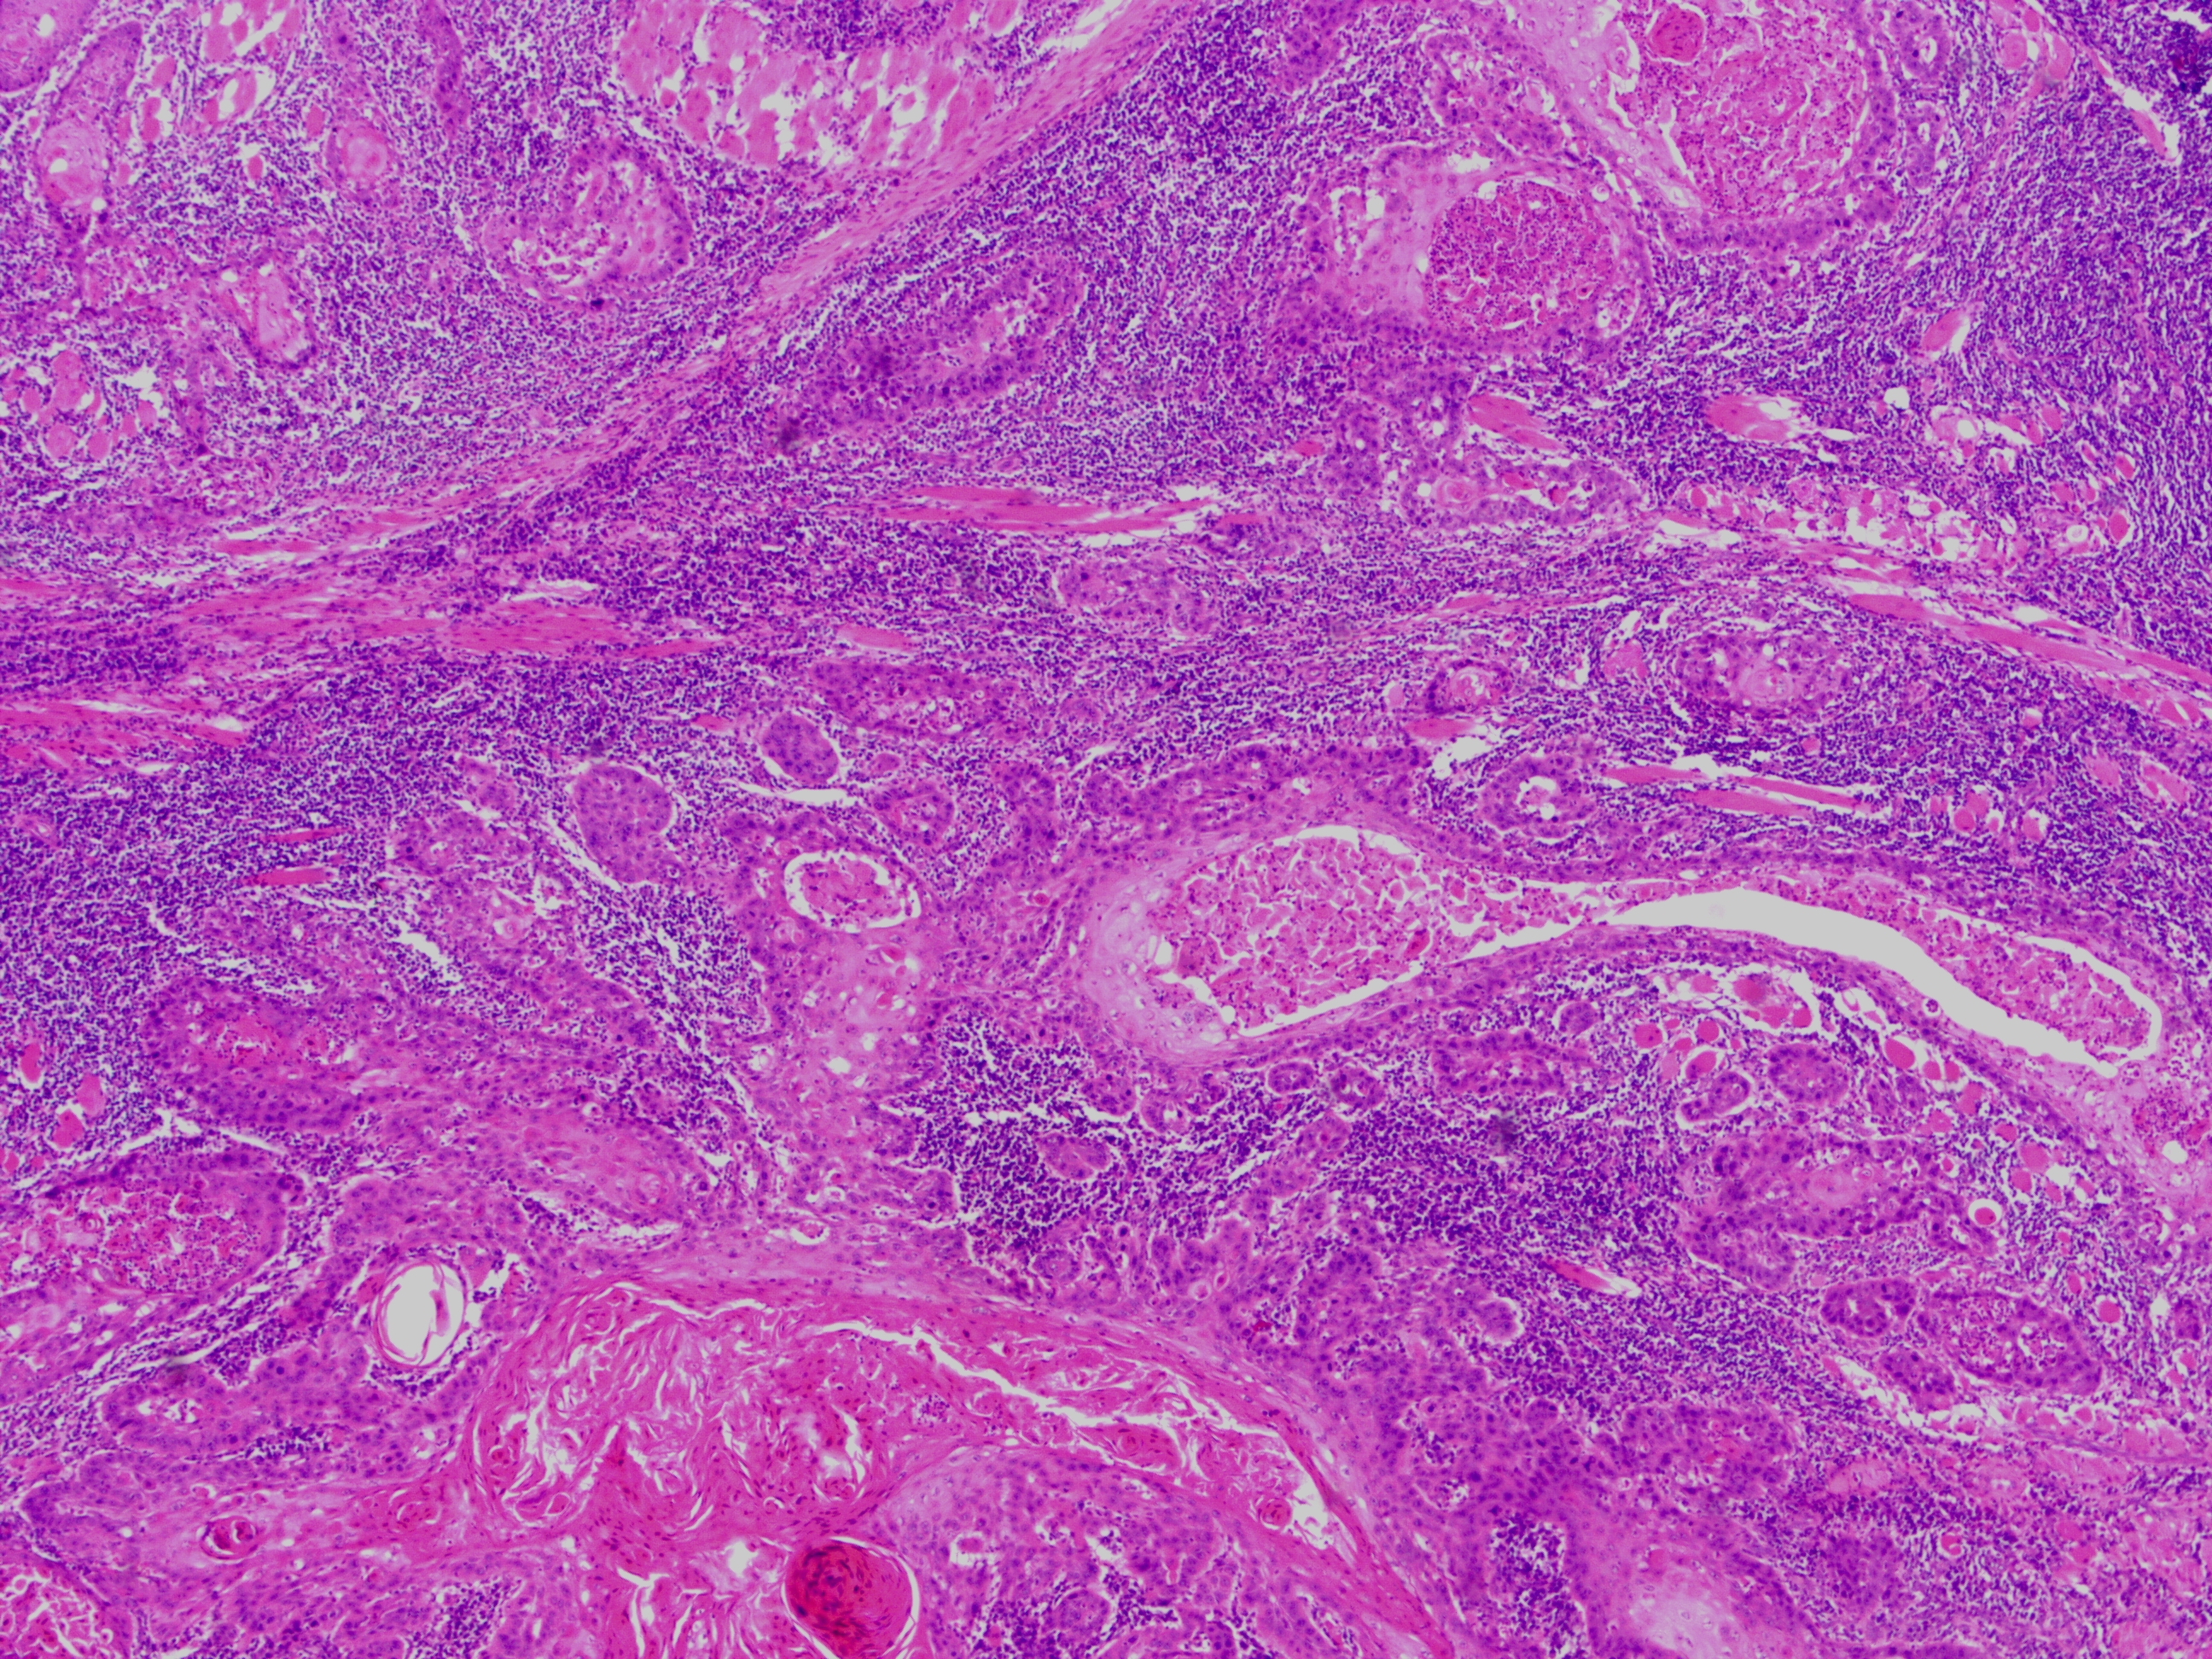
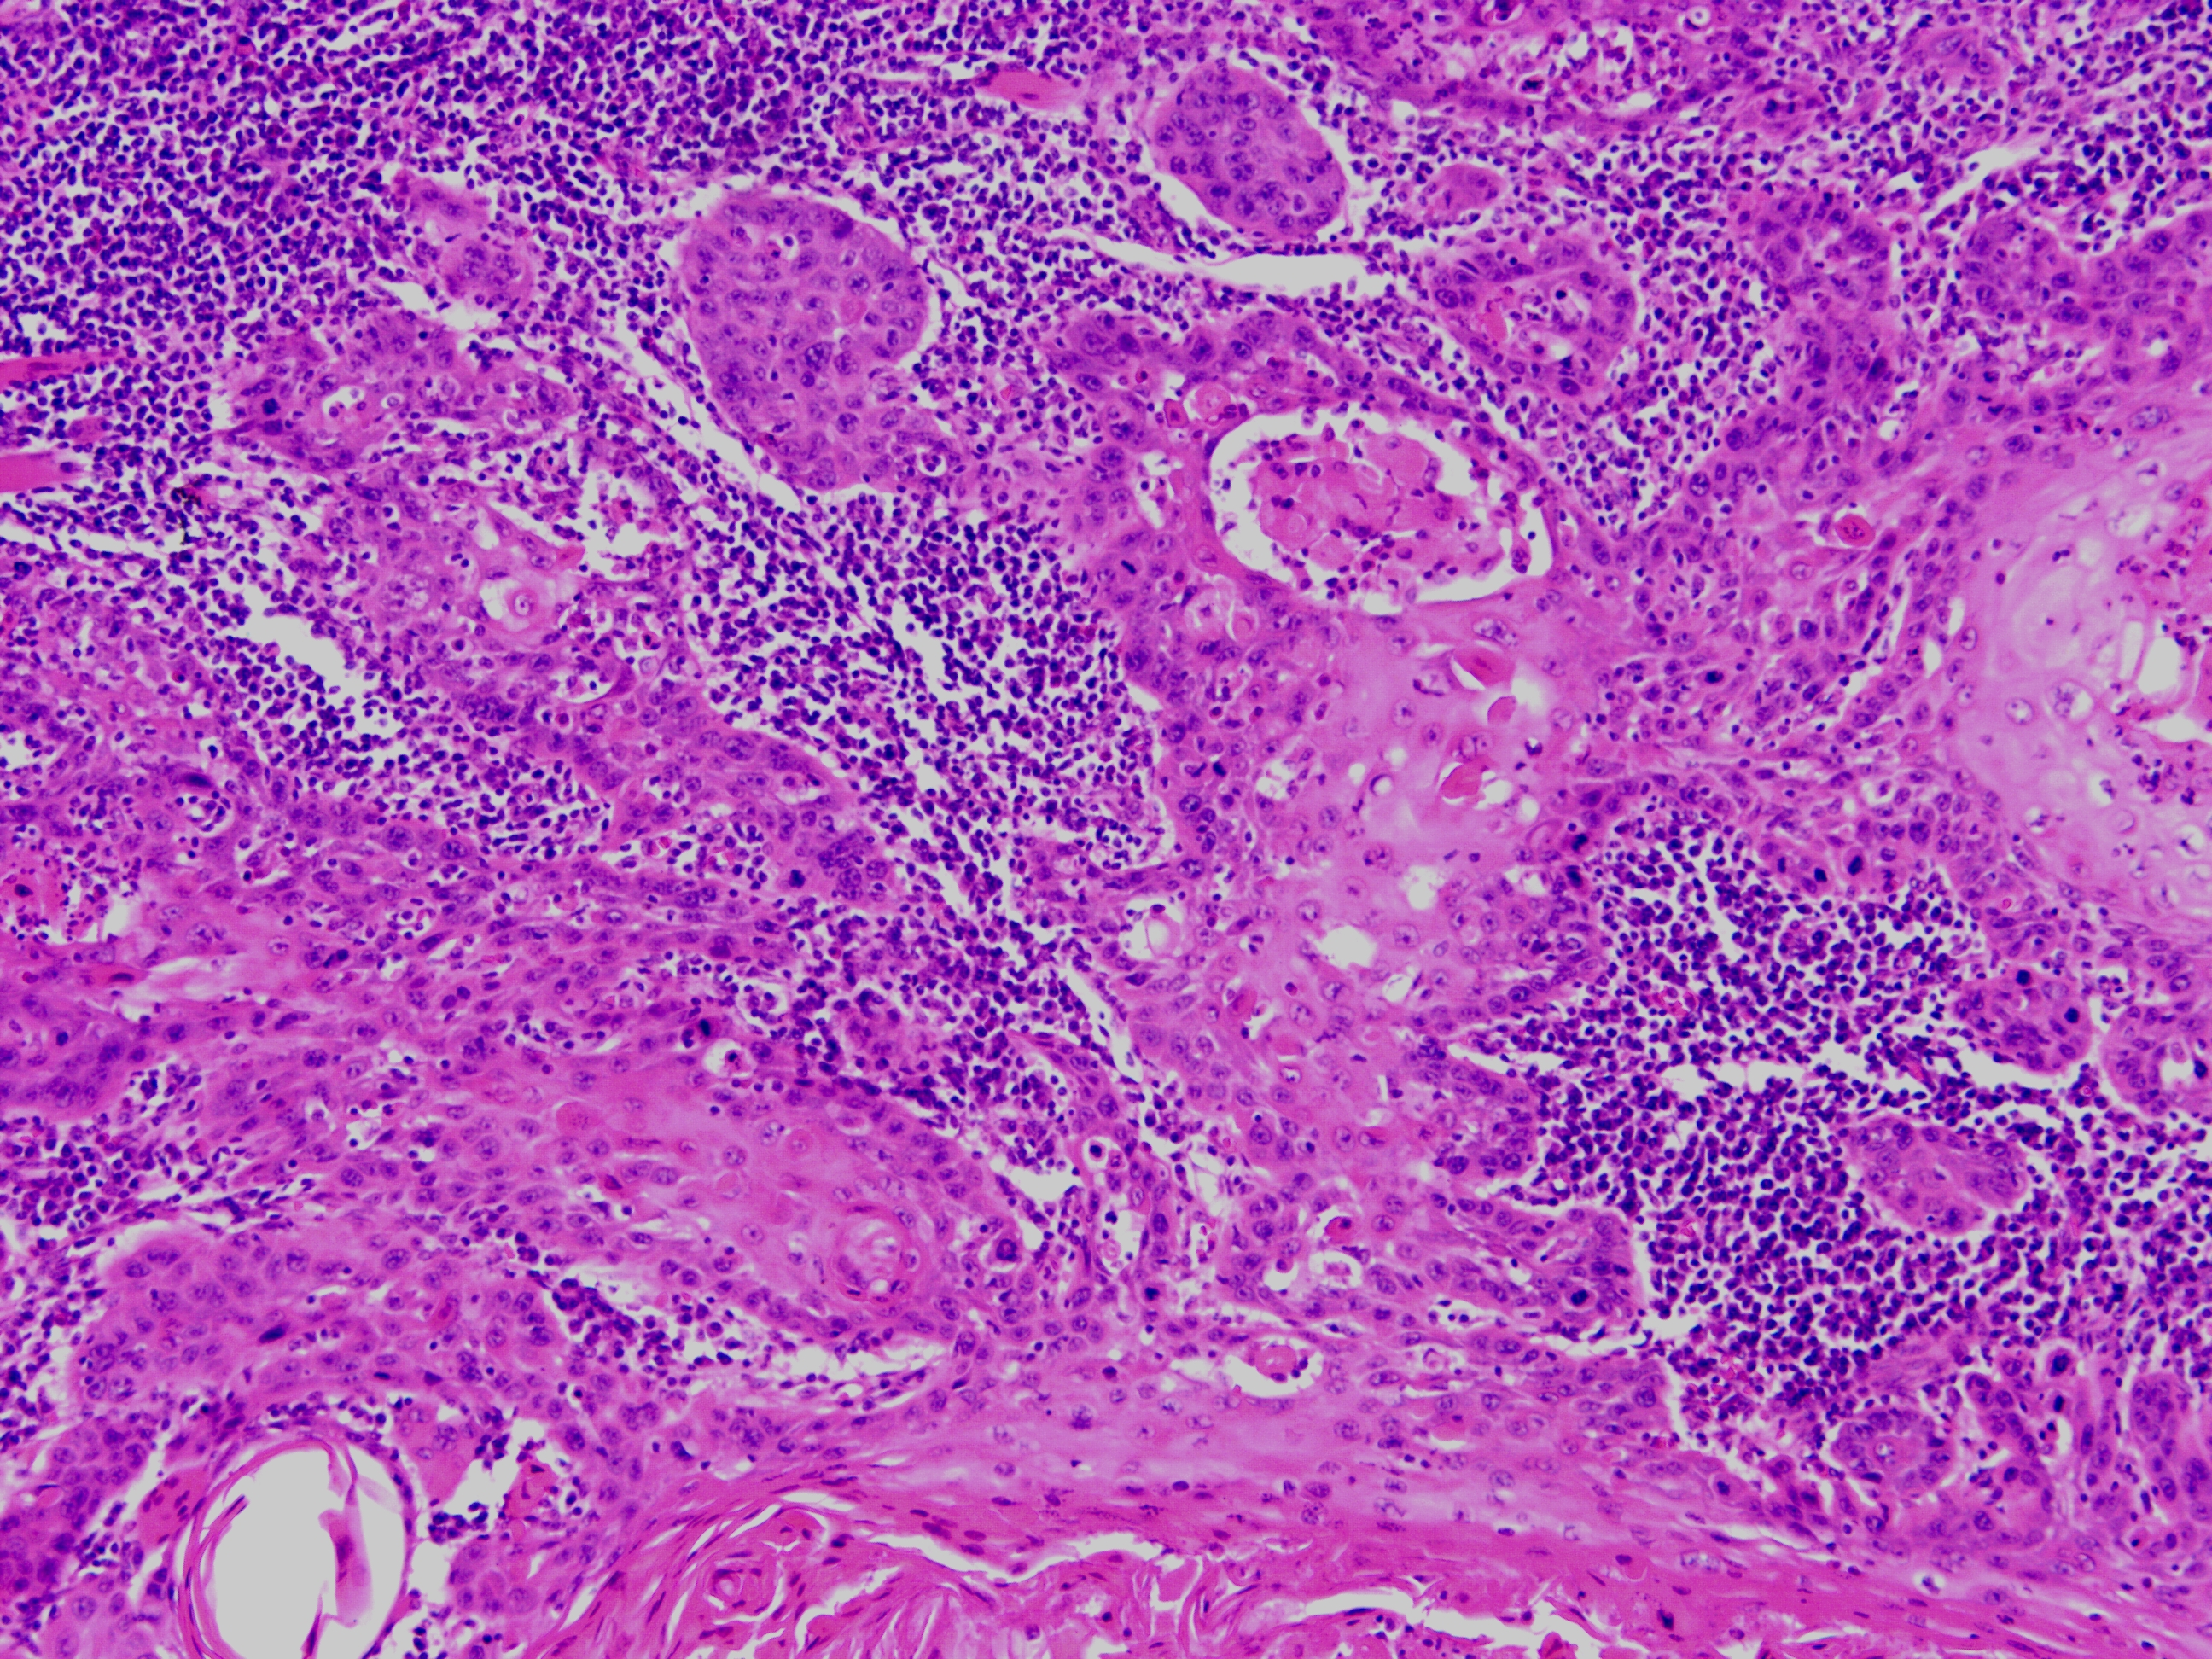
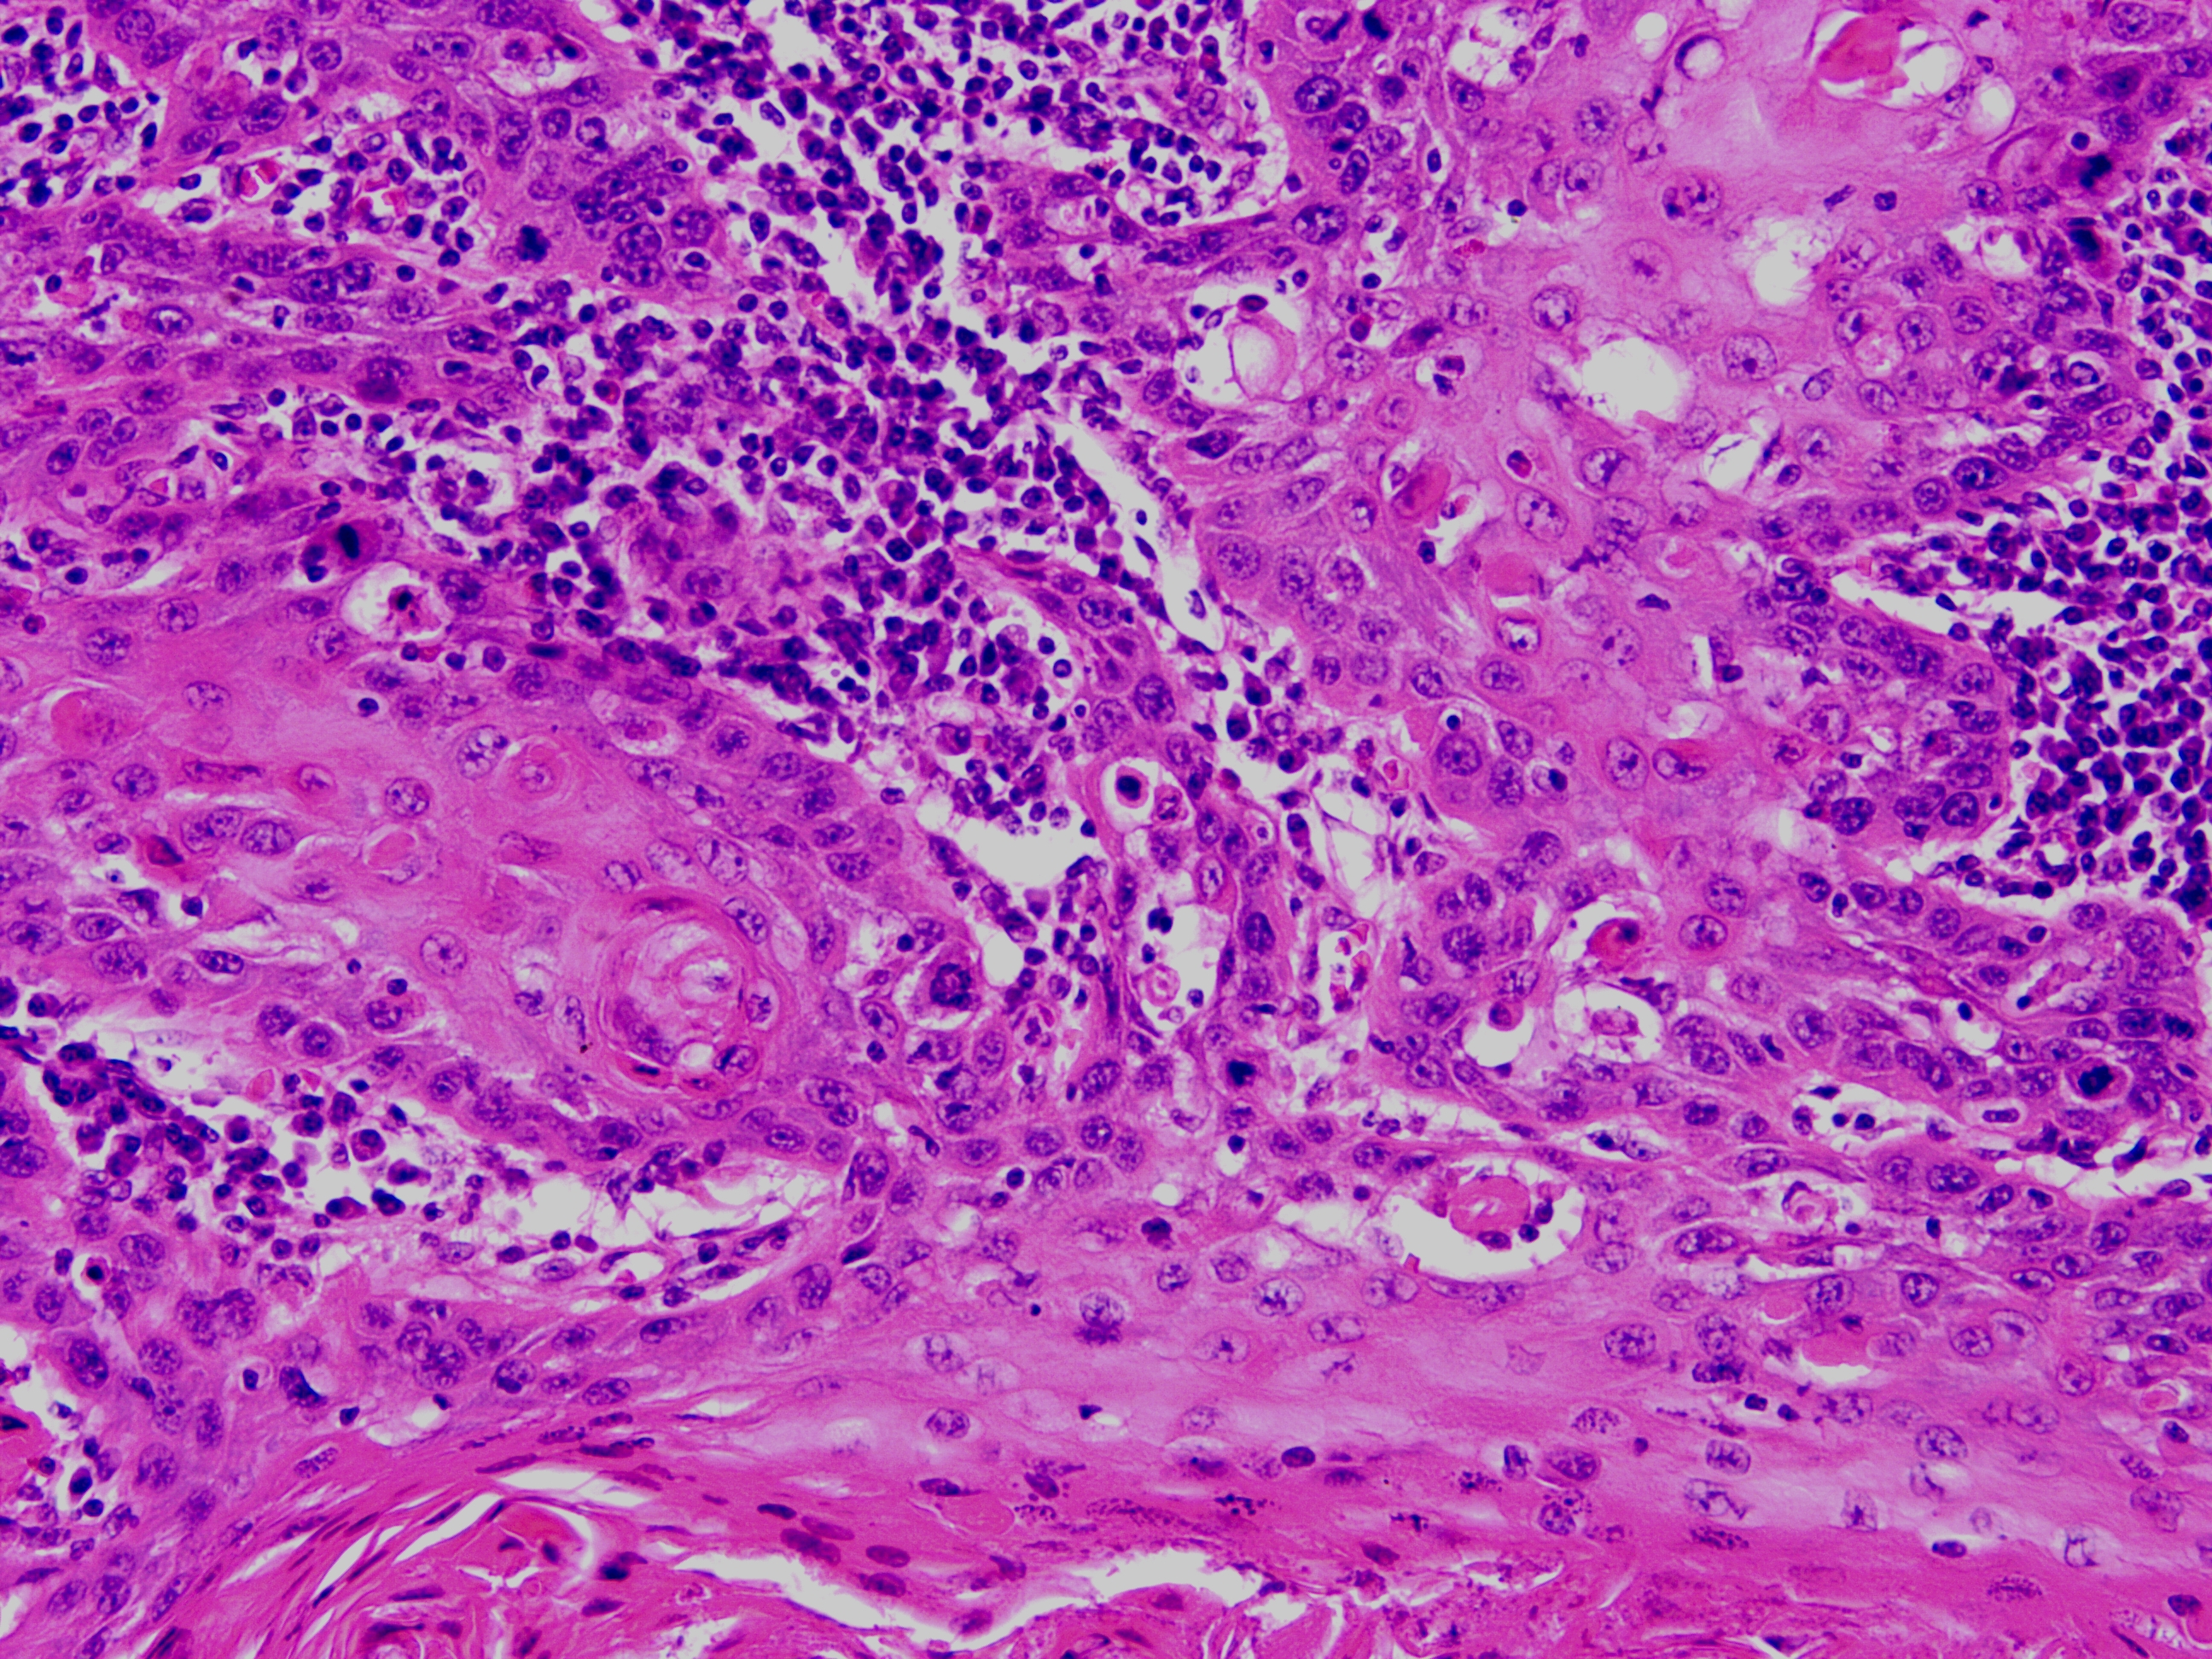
Light microscopy, hematoxylin and eosin stain, tissue from the tongue. In view is the central part of the tumor with objectives of 4×, 10× and 20×, in that order.
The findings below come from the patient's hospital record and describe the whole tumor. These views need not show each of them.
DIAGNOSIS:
Oral squamous cell carcinoma, well differentiated.
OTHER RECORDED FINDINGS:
No evidence of vascular invasion, perineural invasion (PNI) or regional lymph node metastasis is recorded. The resection margin was clear of tumor.